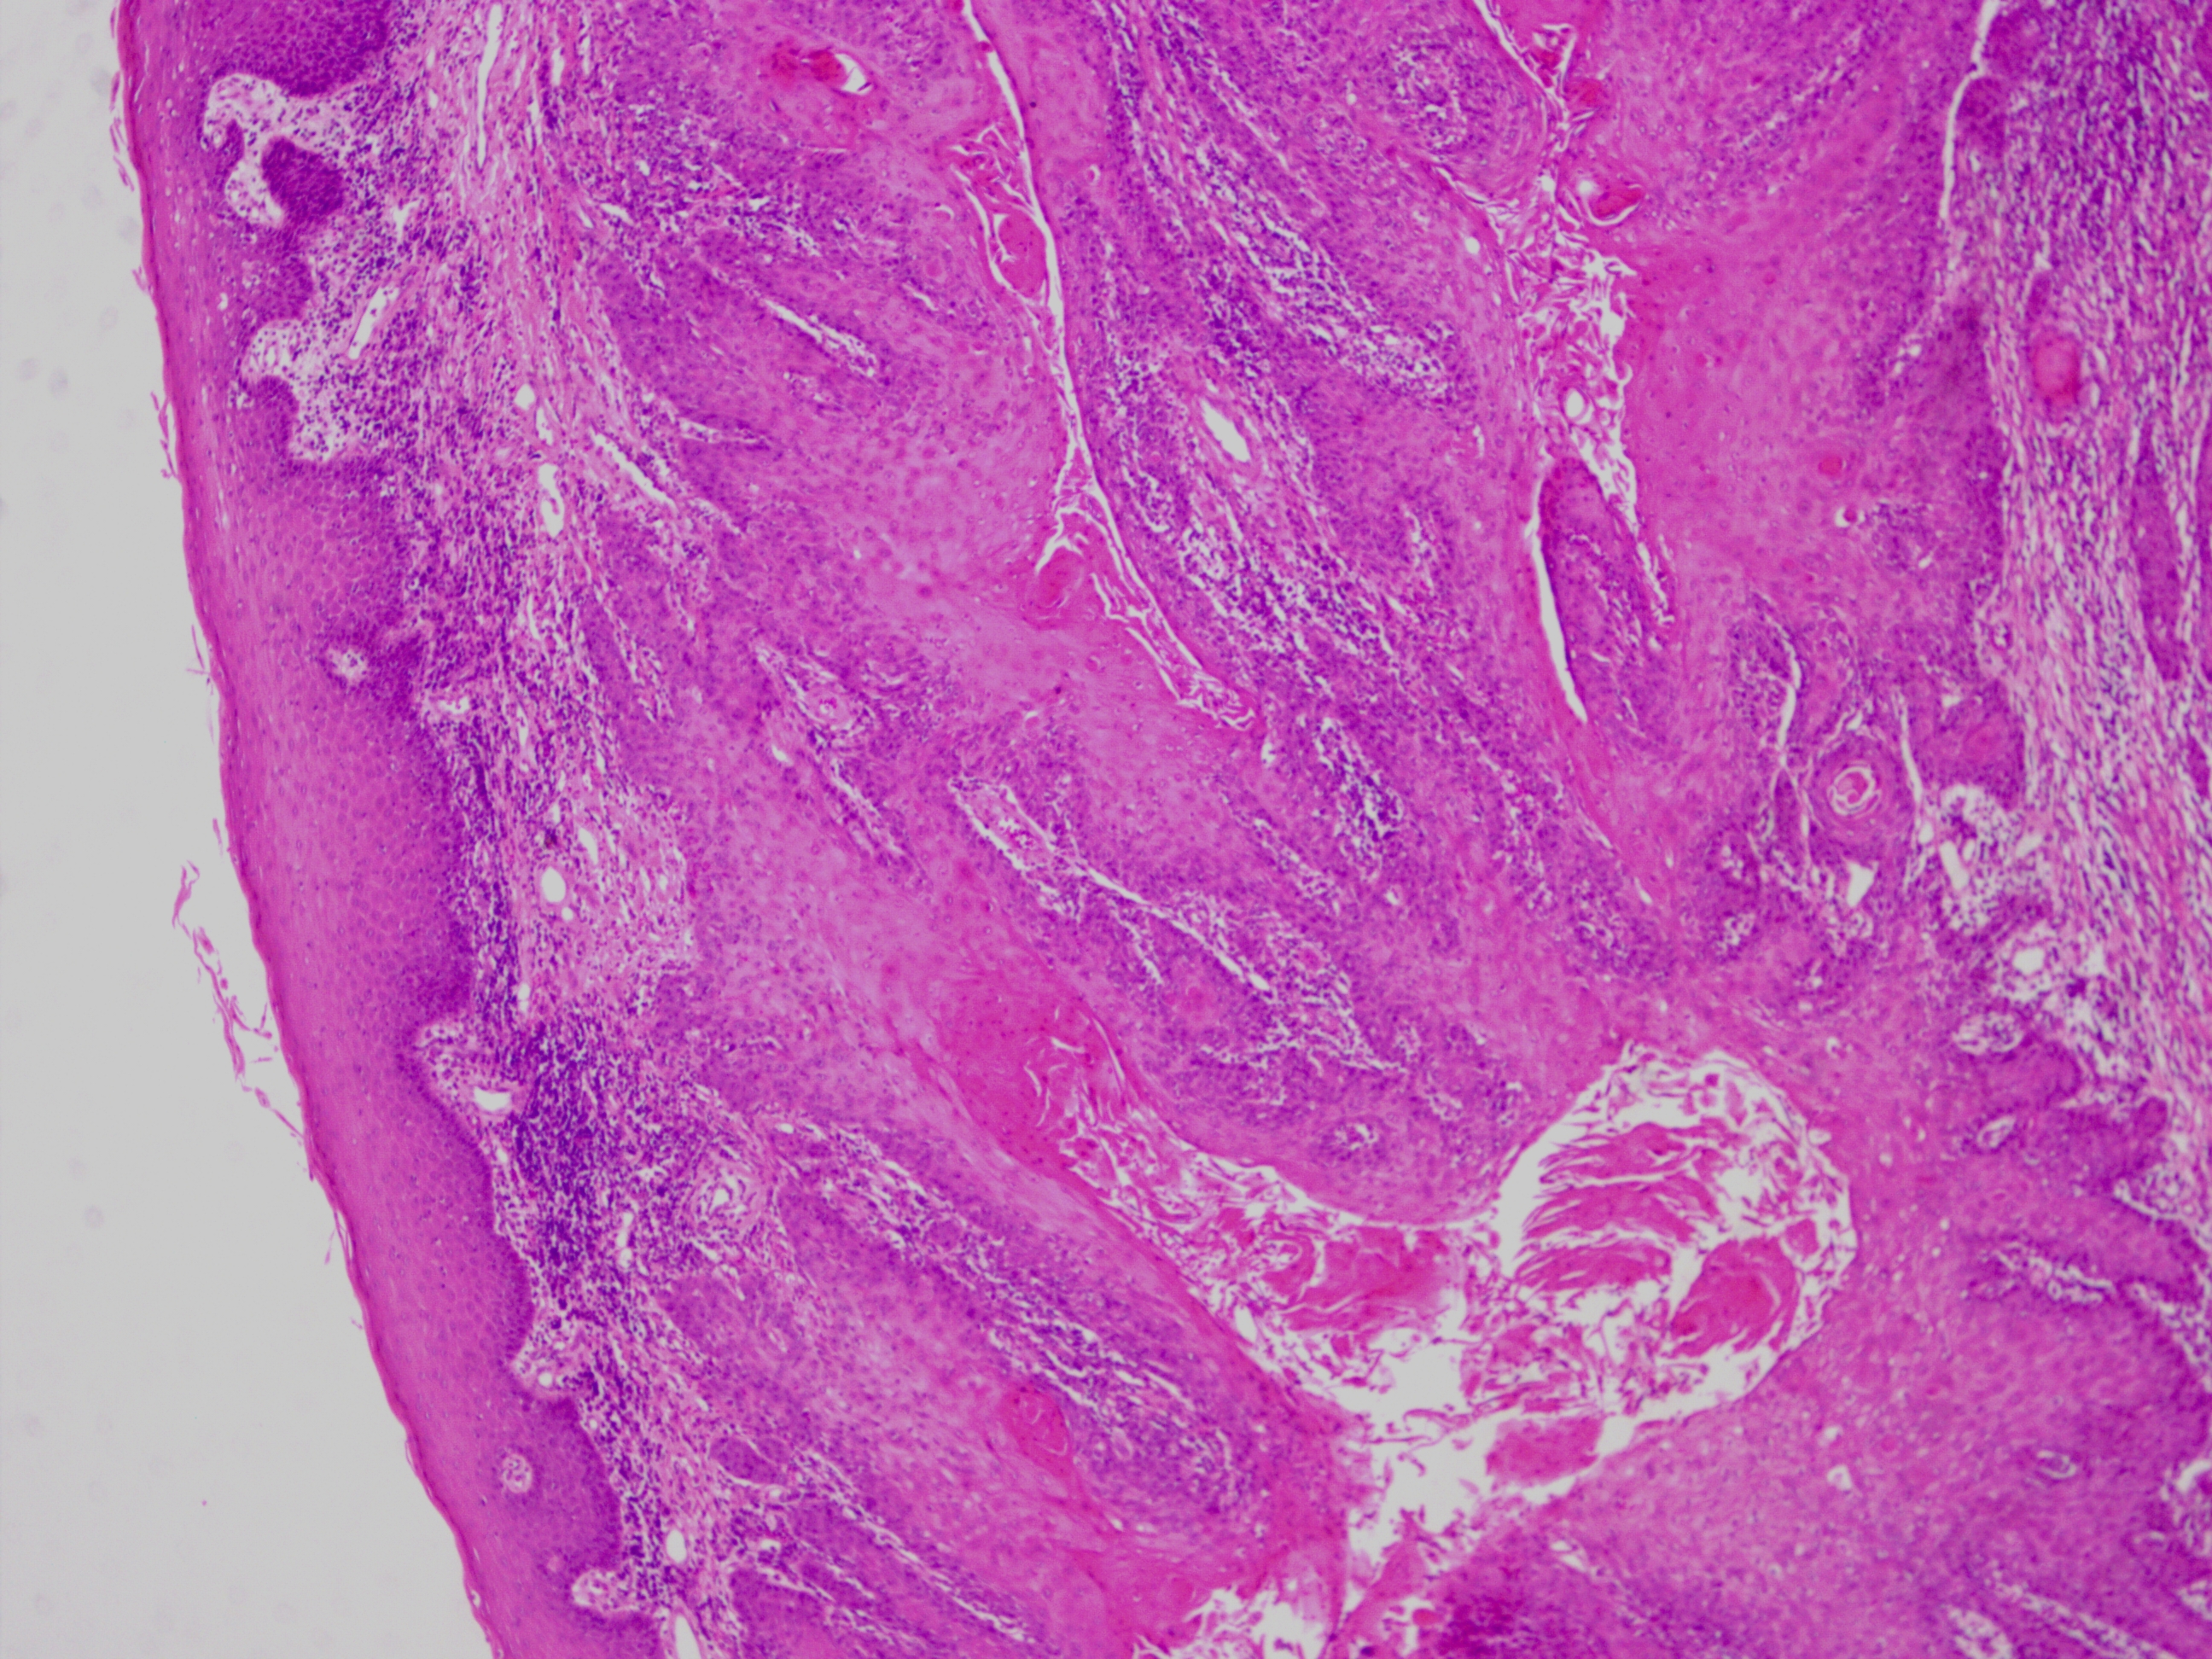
Image 1: H&E stain, 4× objective.
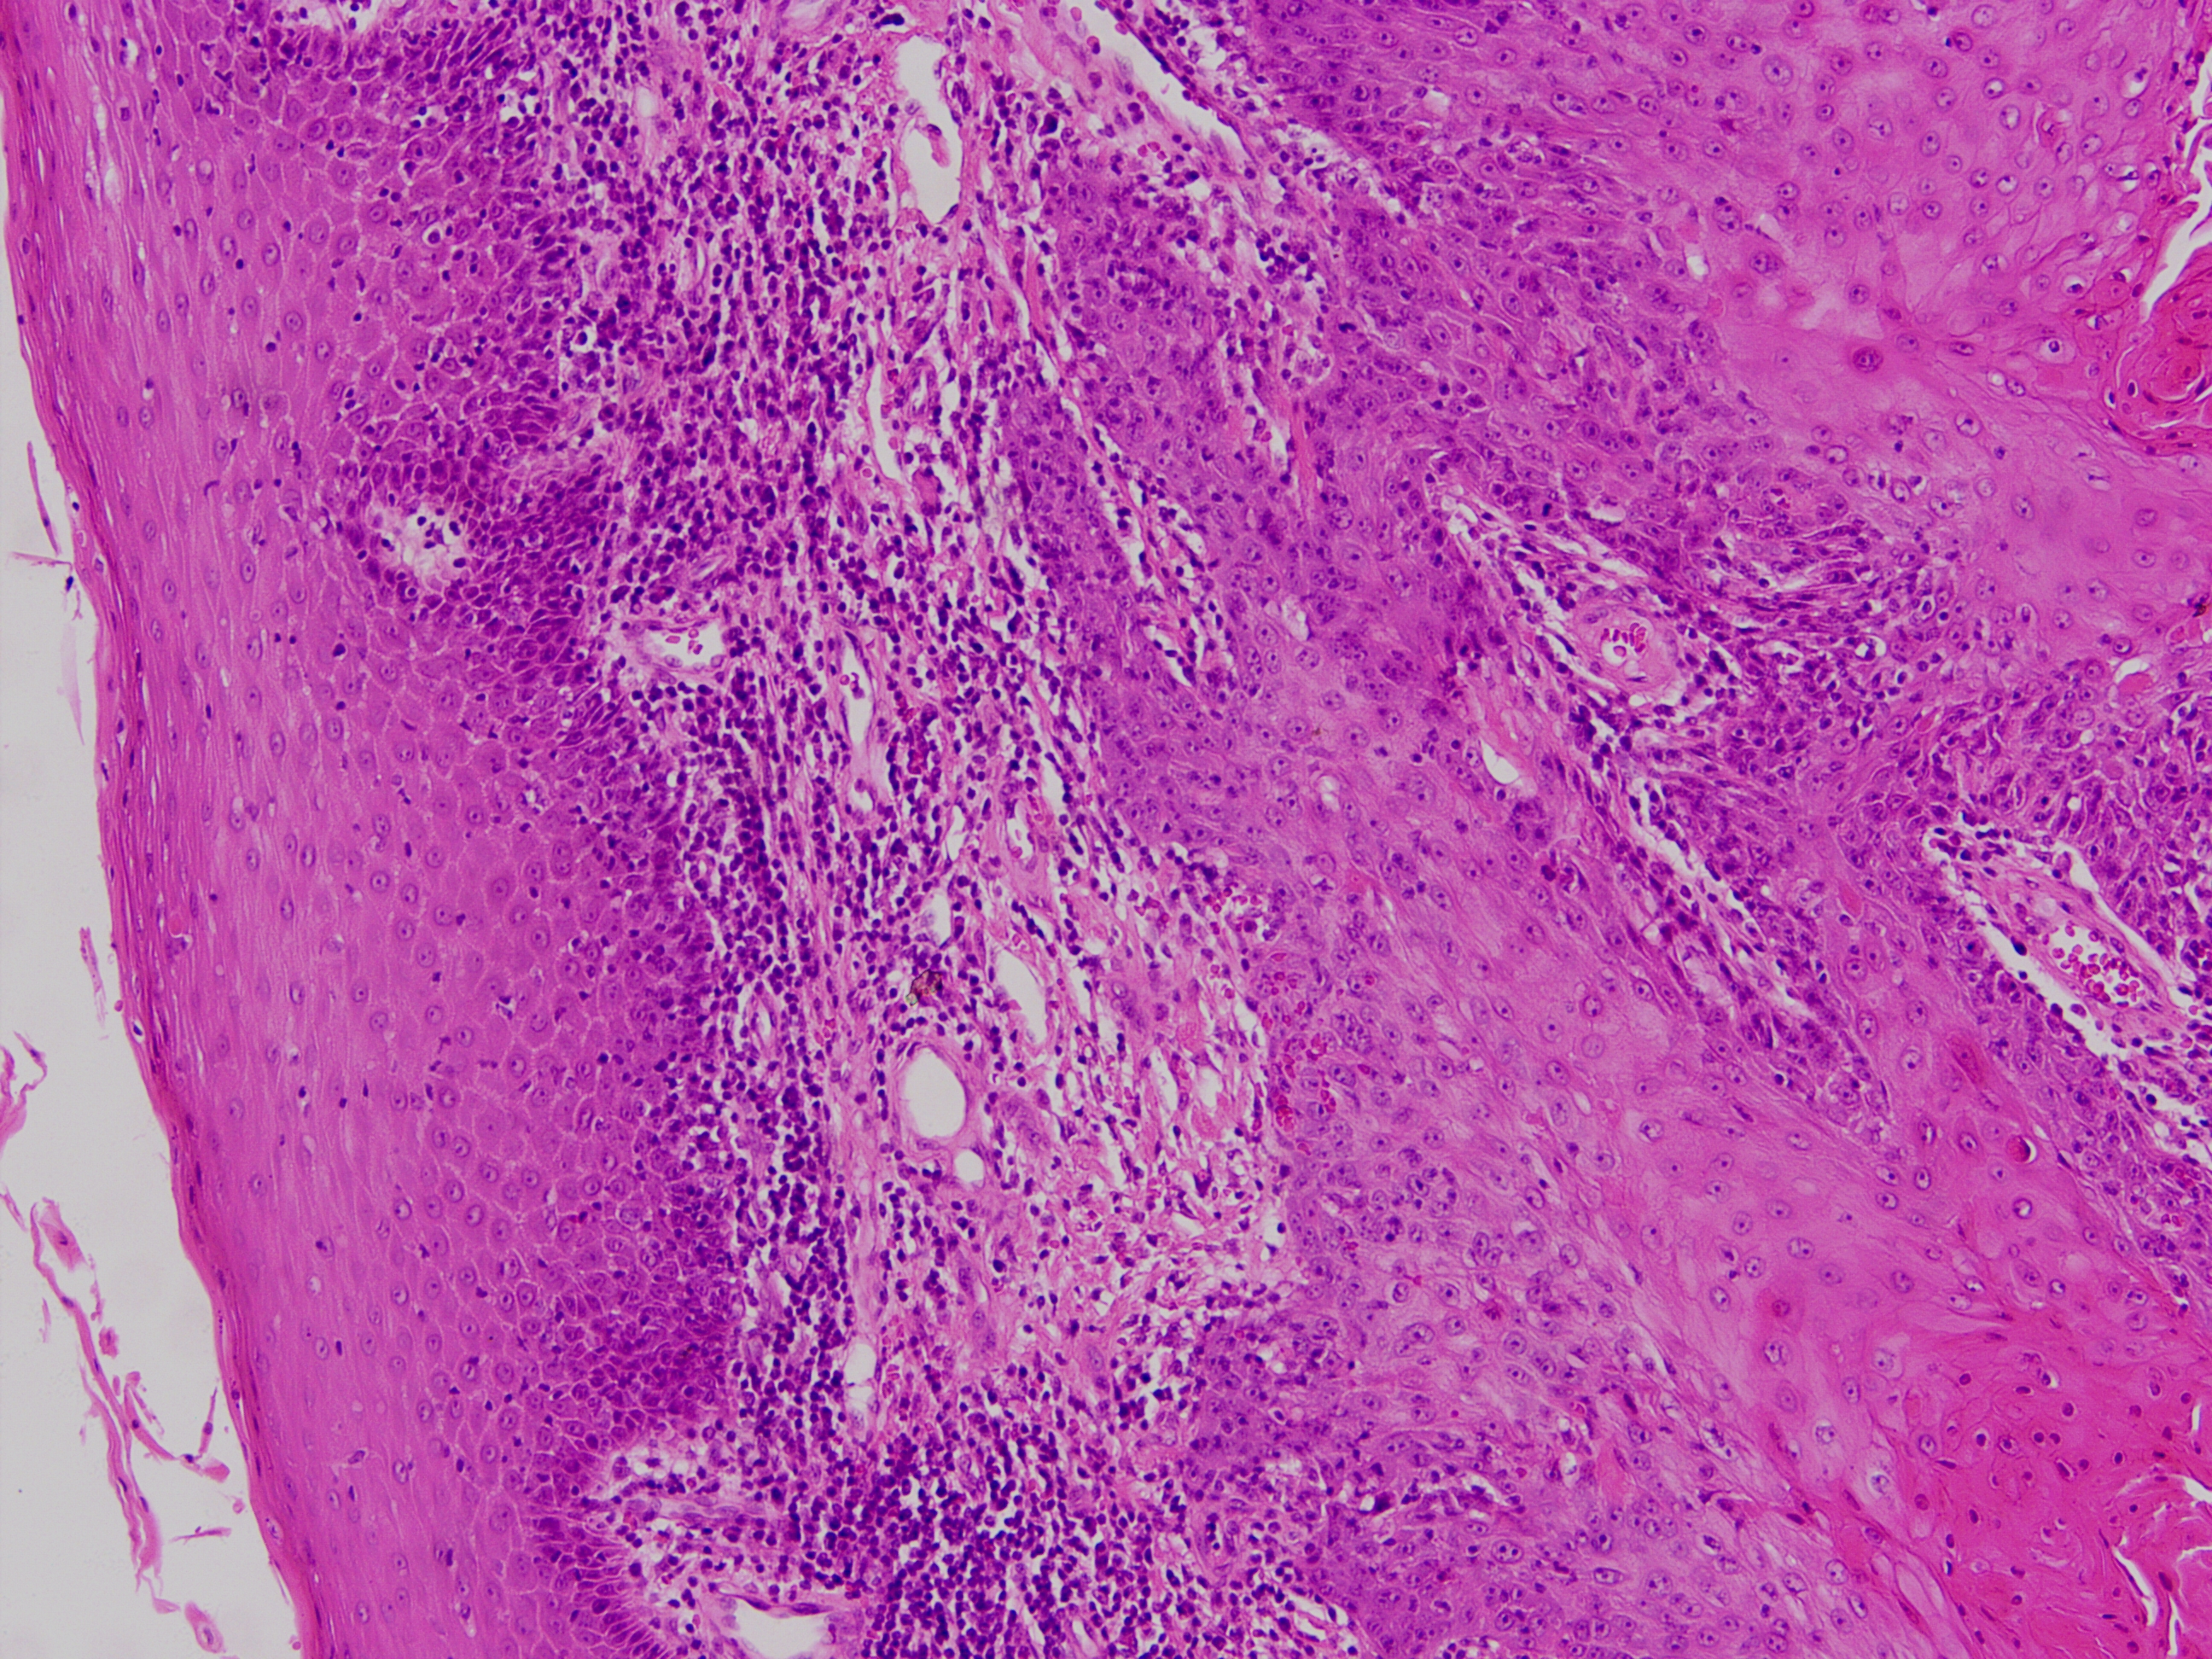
Image 2: H&E stain, 10× objective.
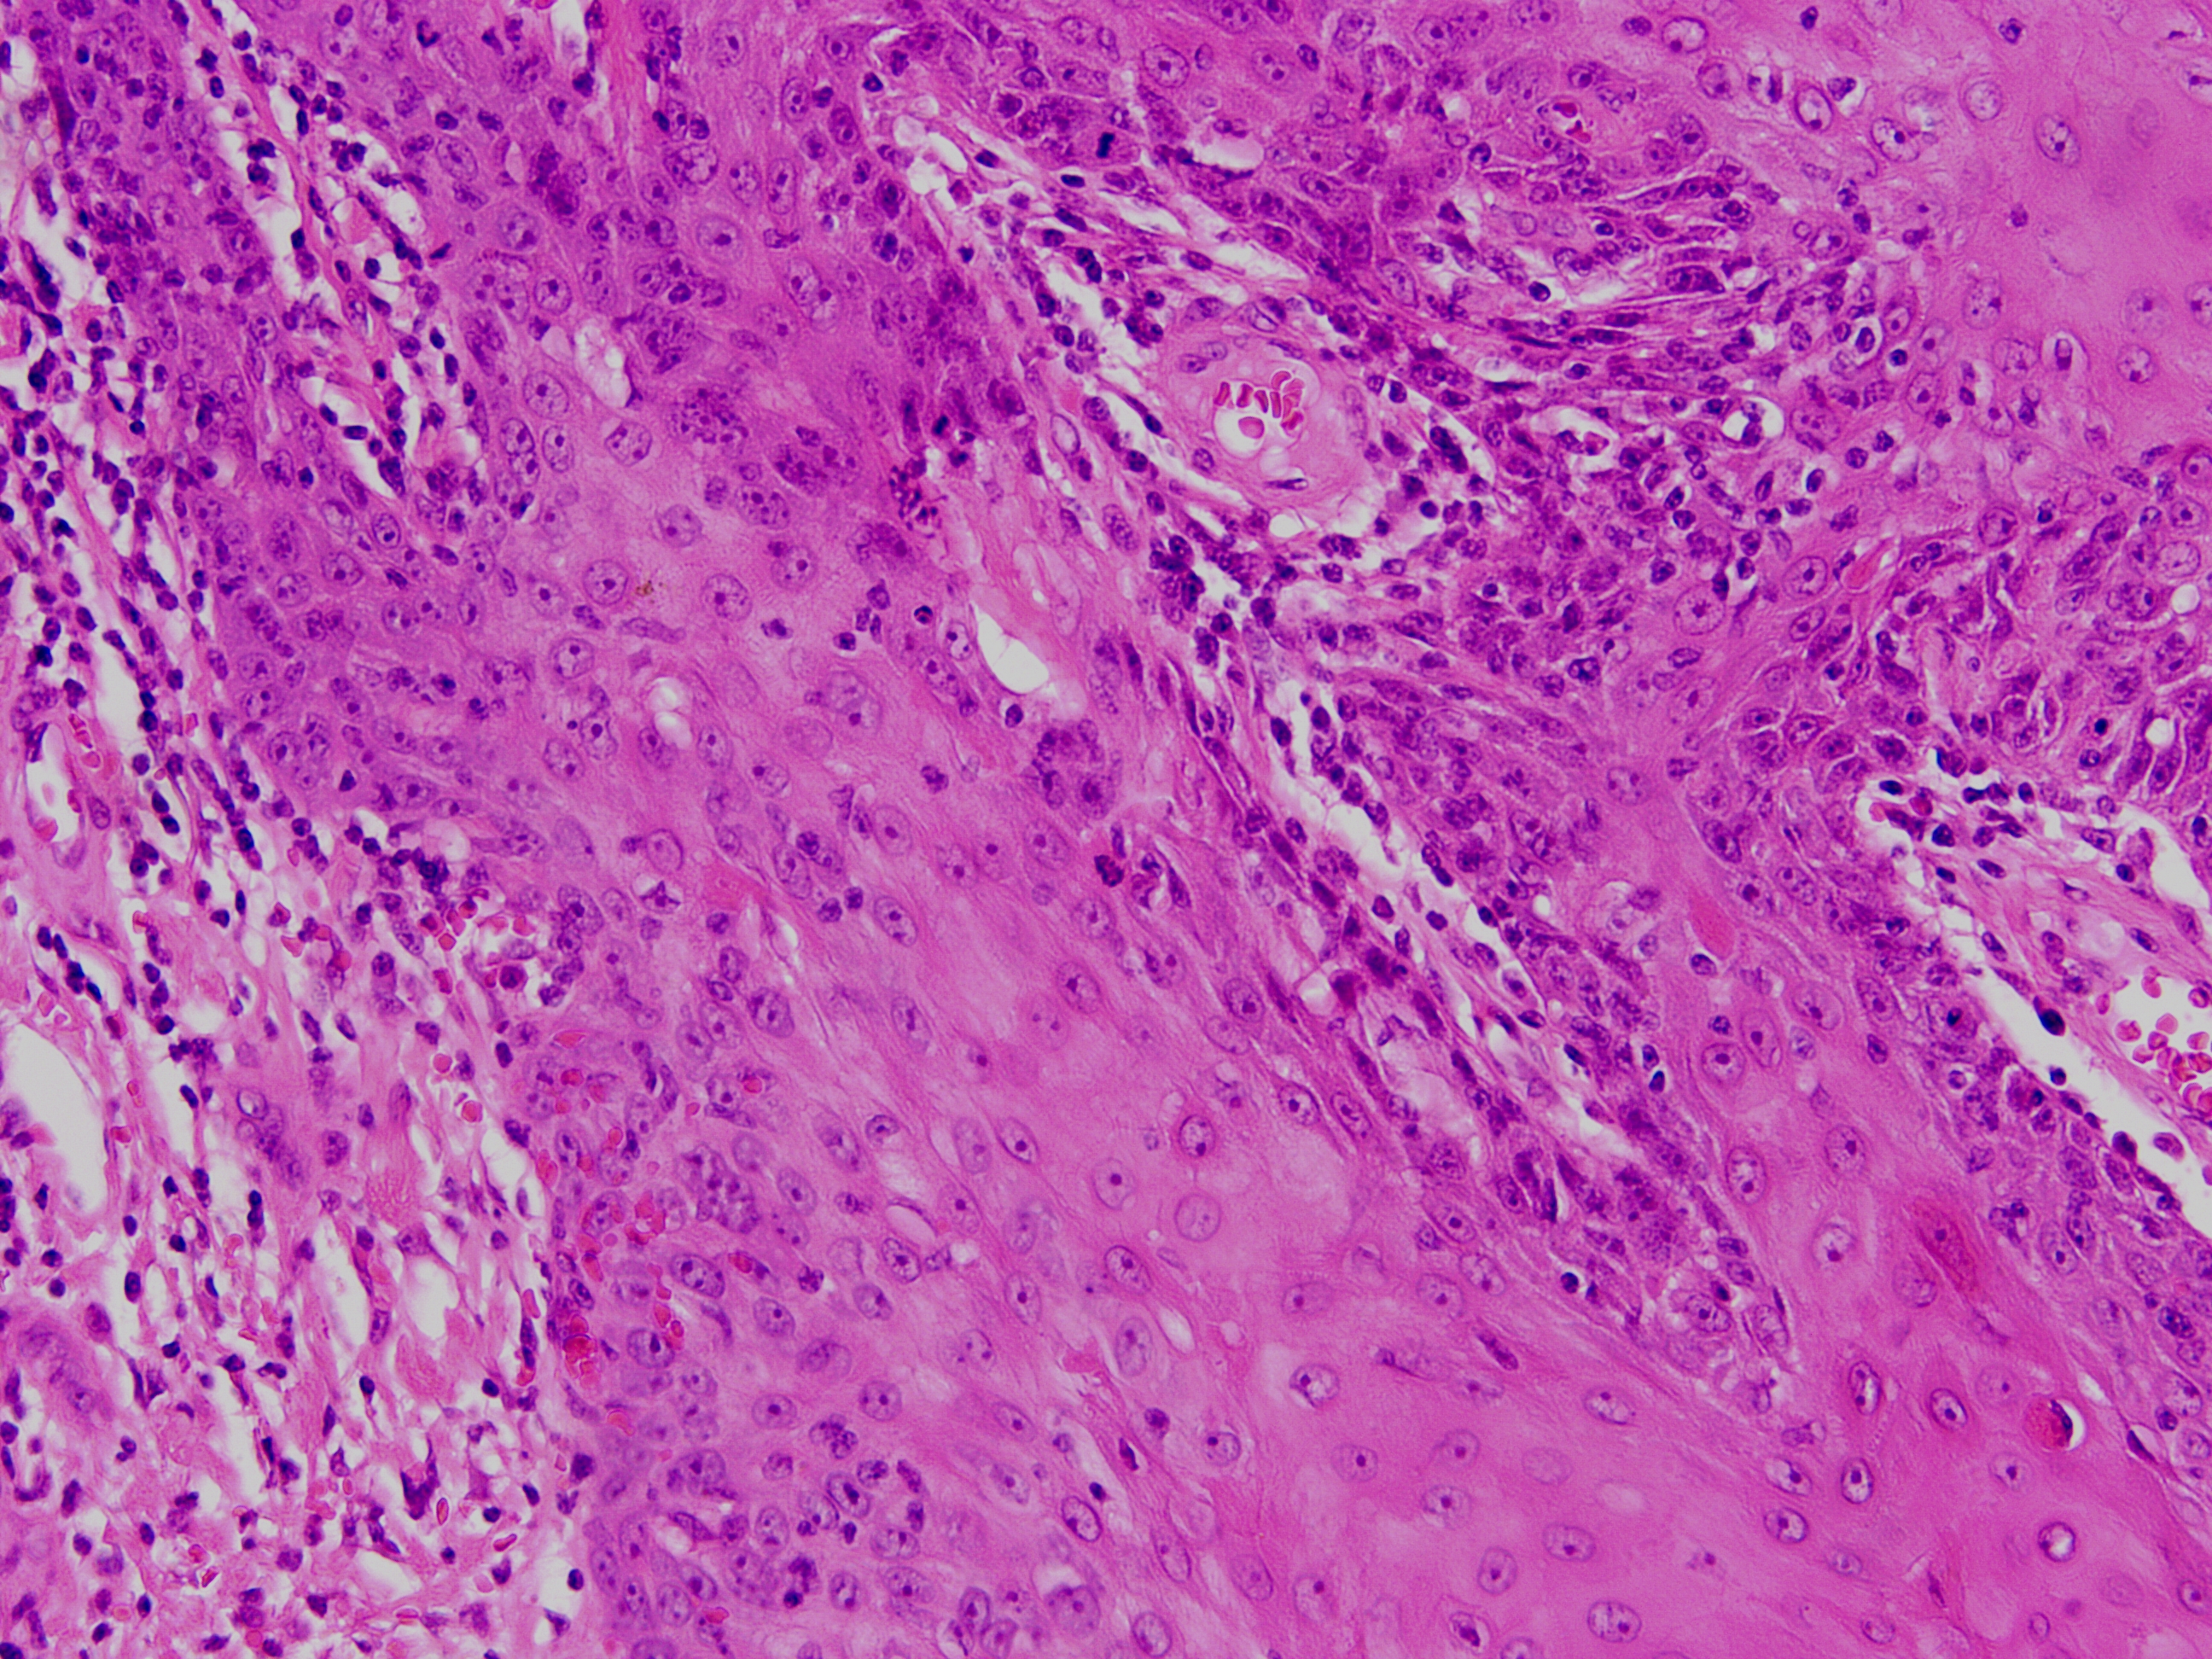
Image 3: H&E stain, 20× objective.
Formalin-fixed, paraffin-embedded tissue from the gingiva or jaw, stained with H&E; three views of one area from the lesion.
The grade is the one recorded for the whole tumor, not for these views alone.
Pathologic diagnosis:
Squamous cell carcinoma, moderately differentiated.